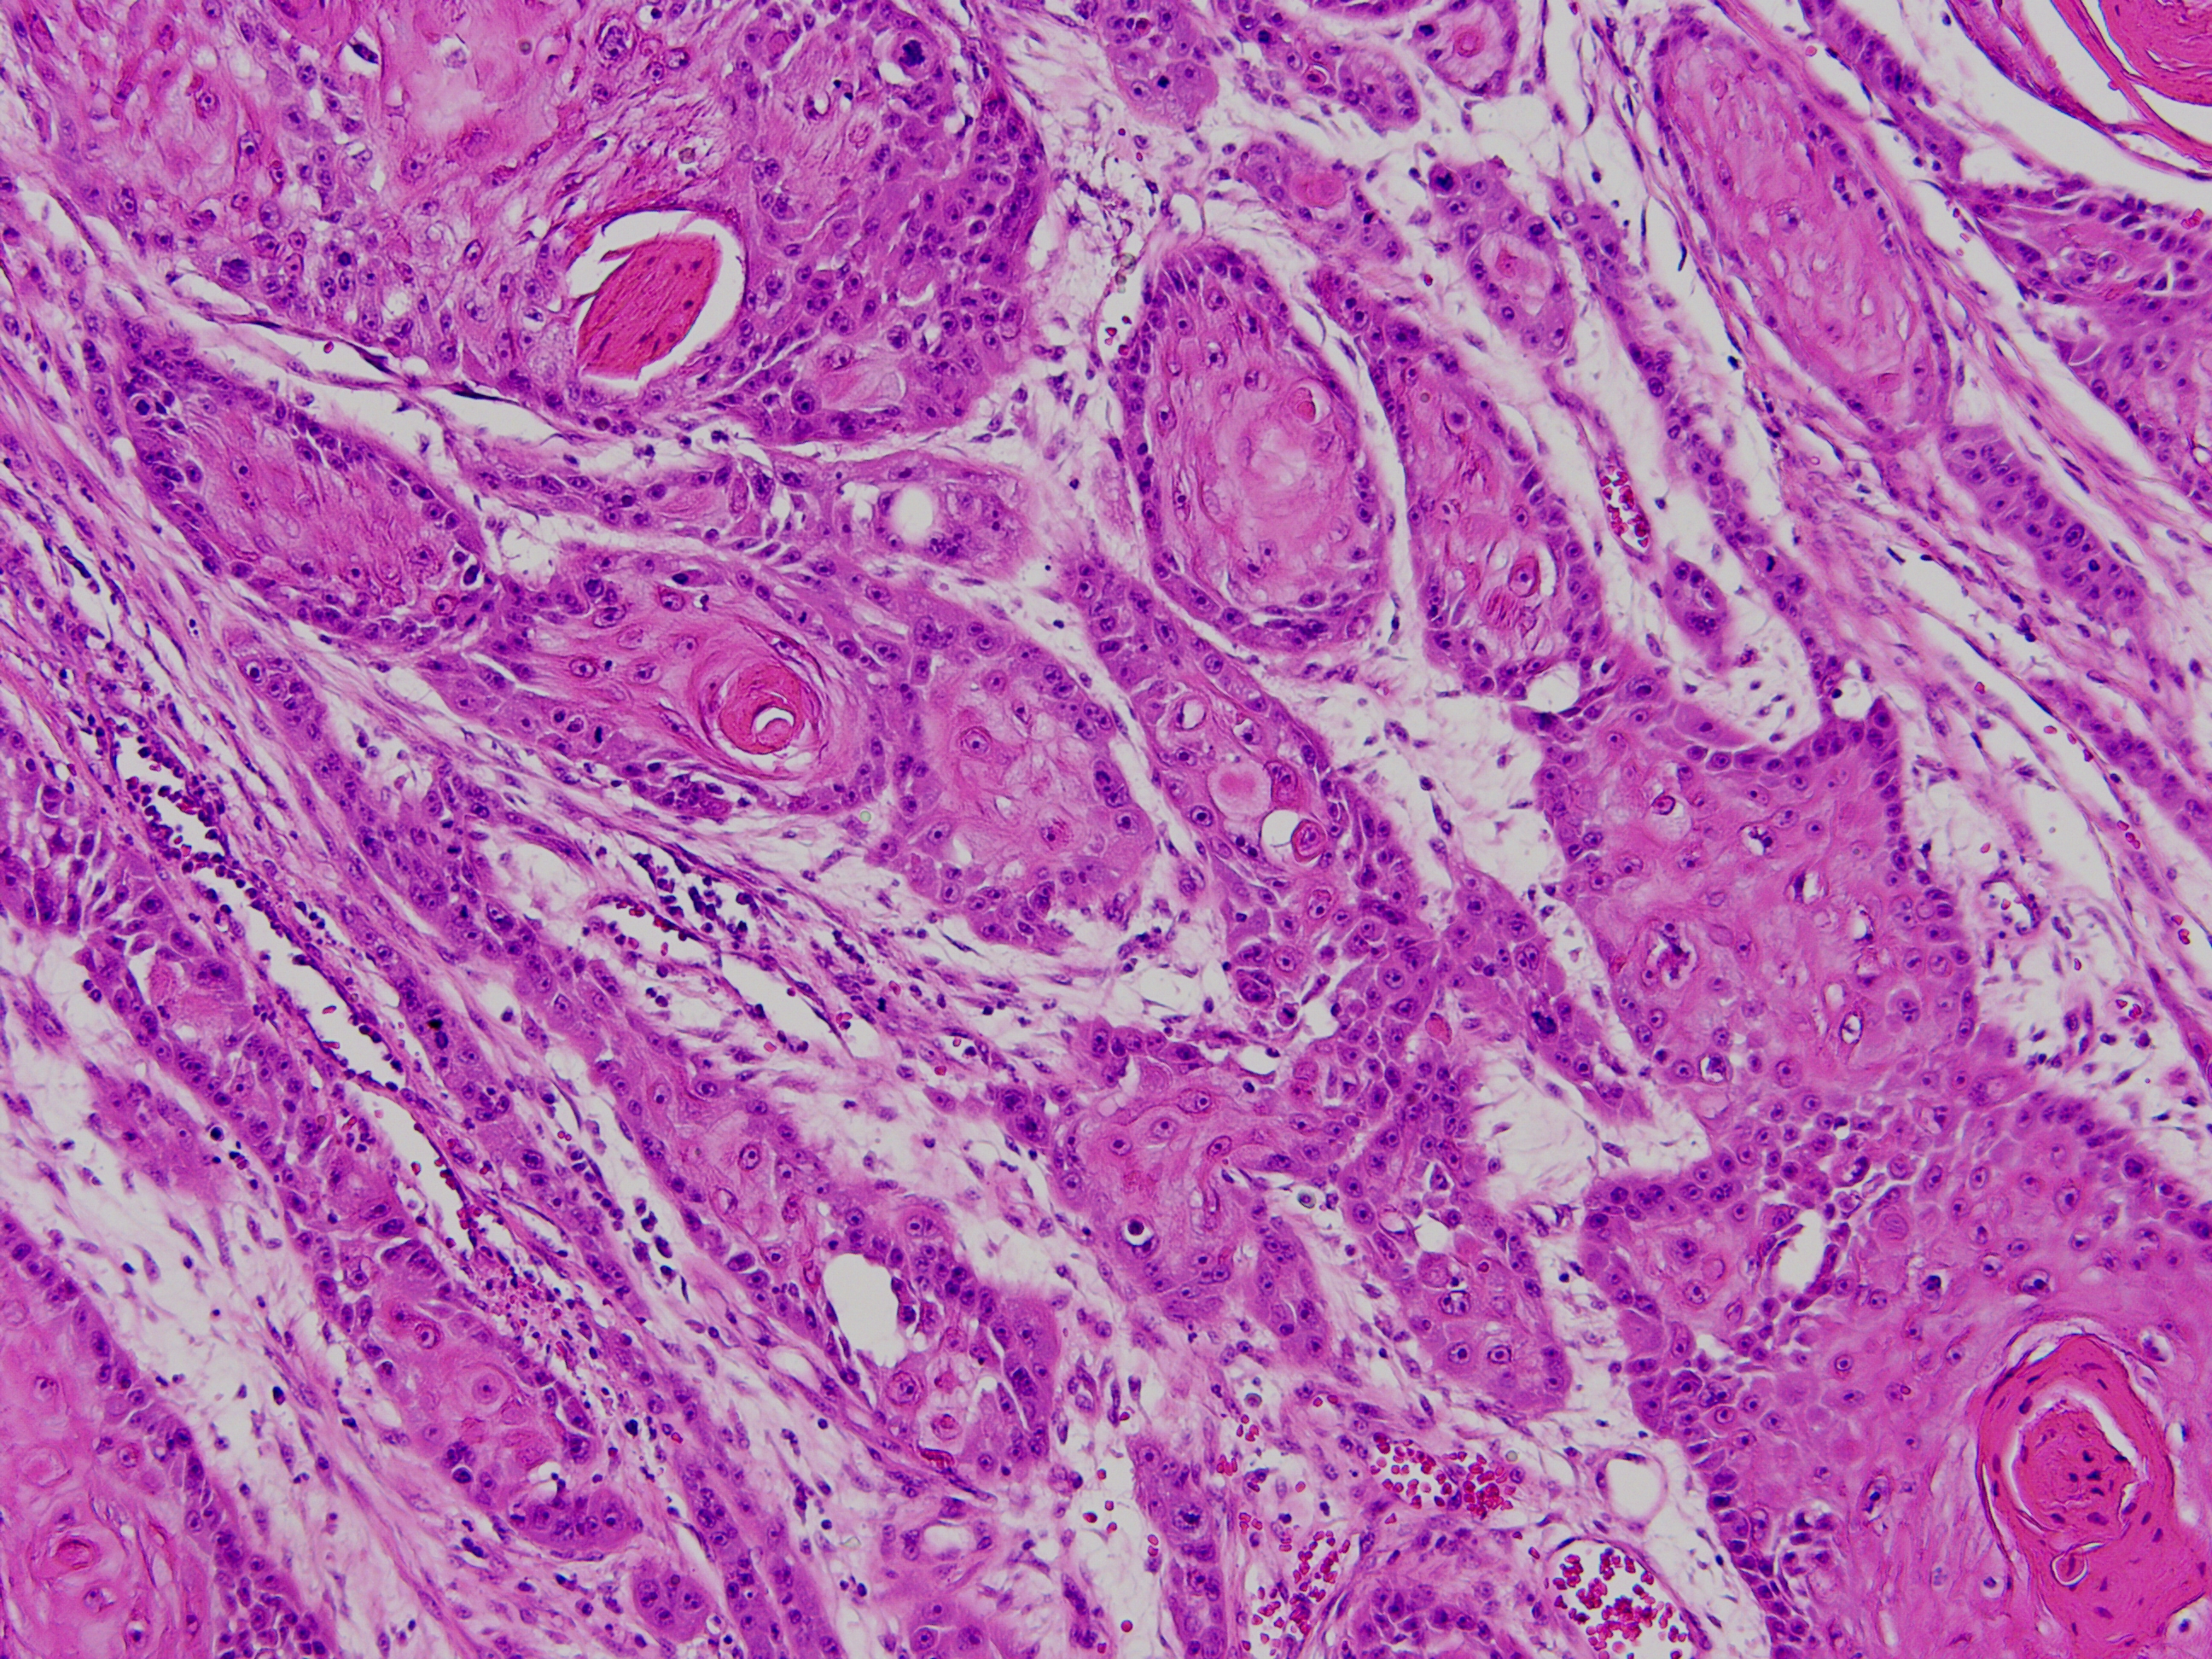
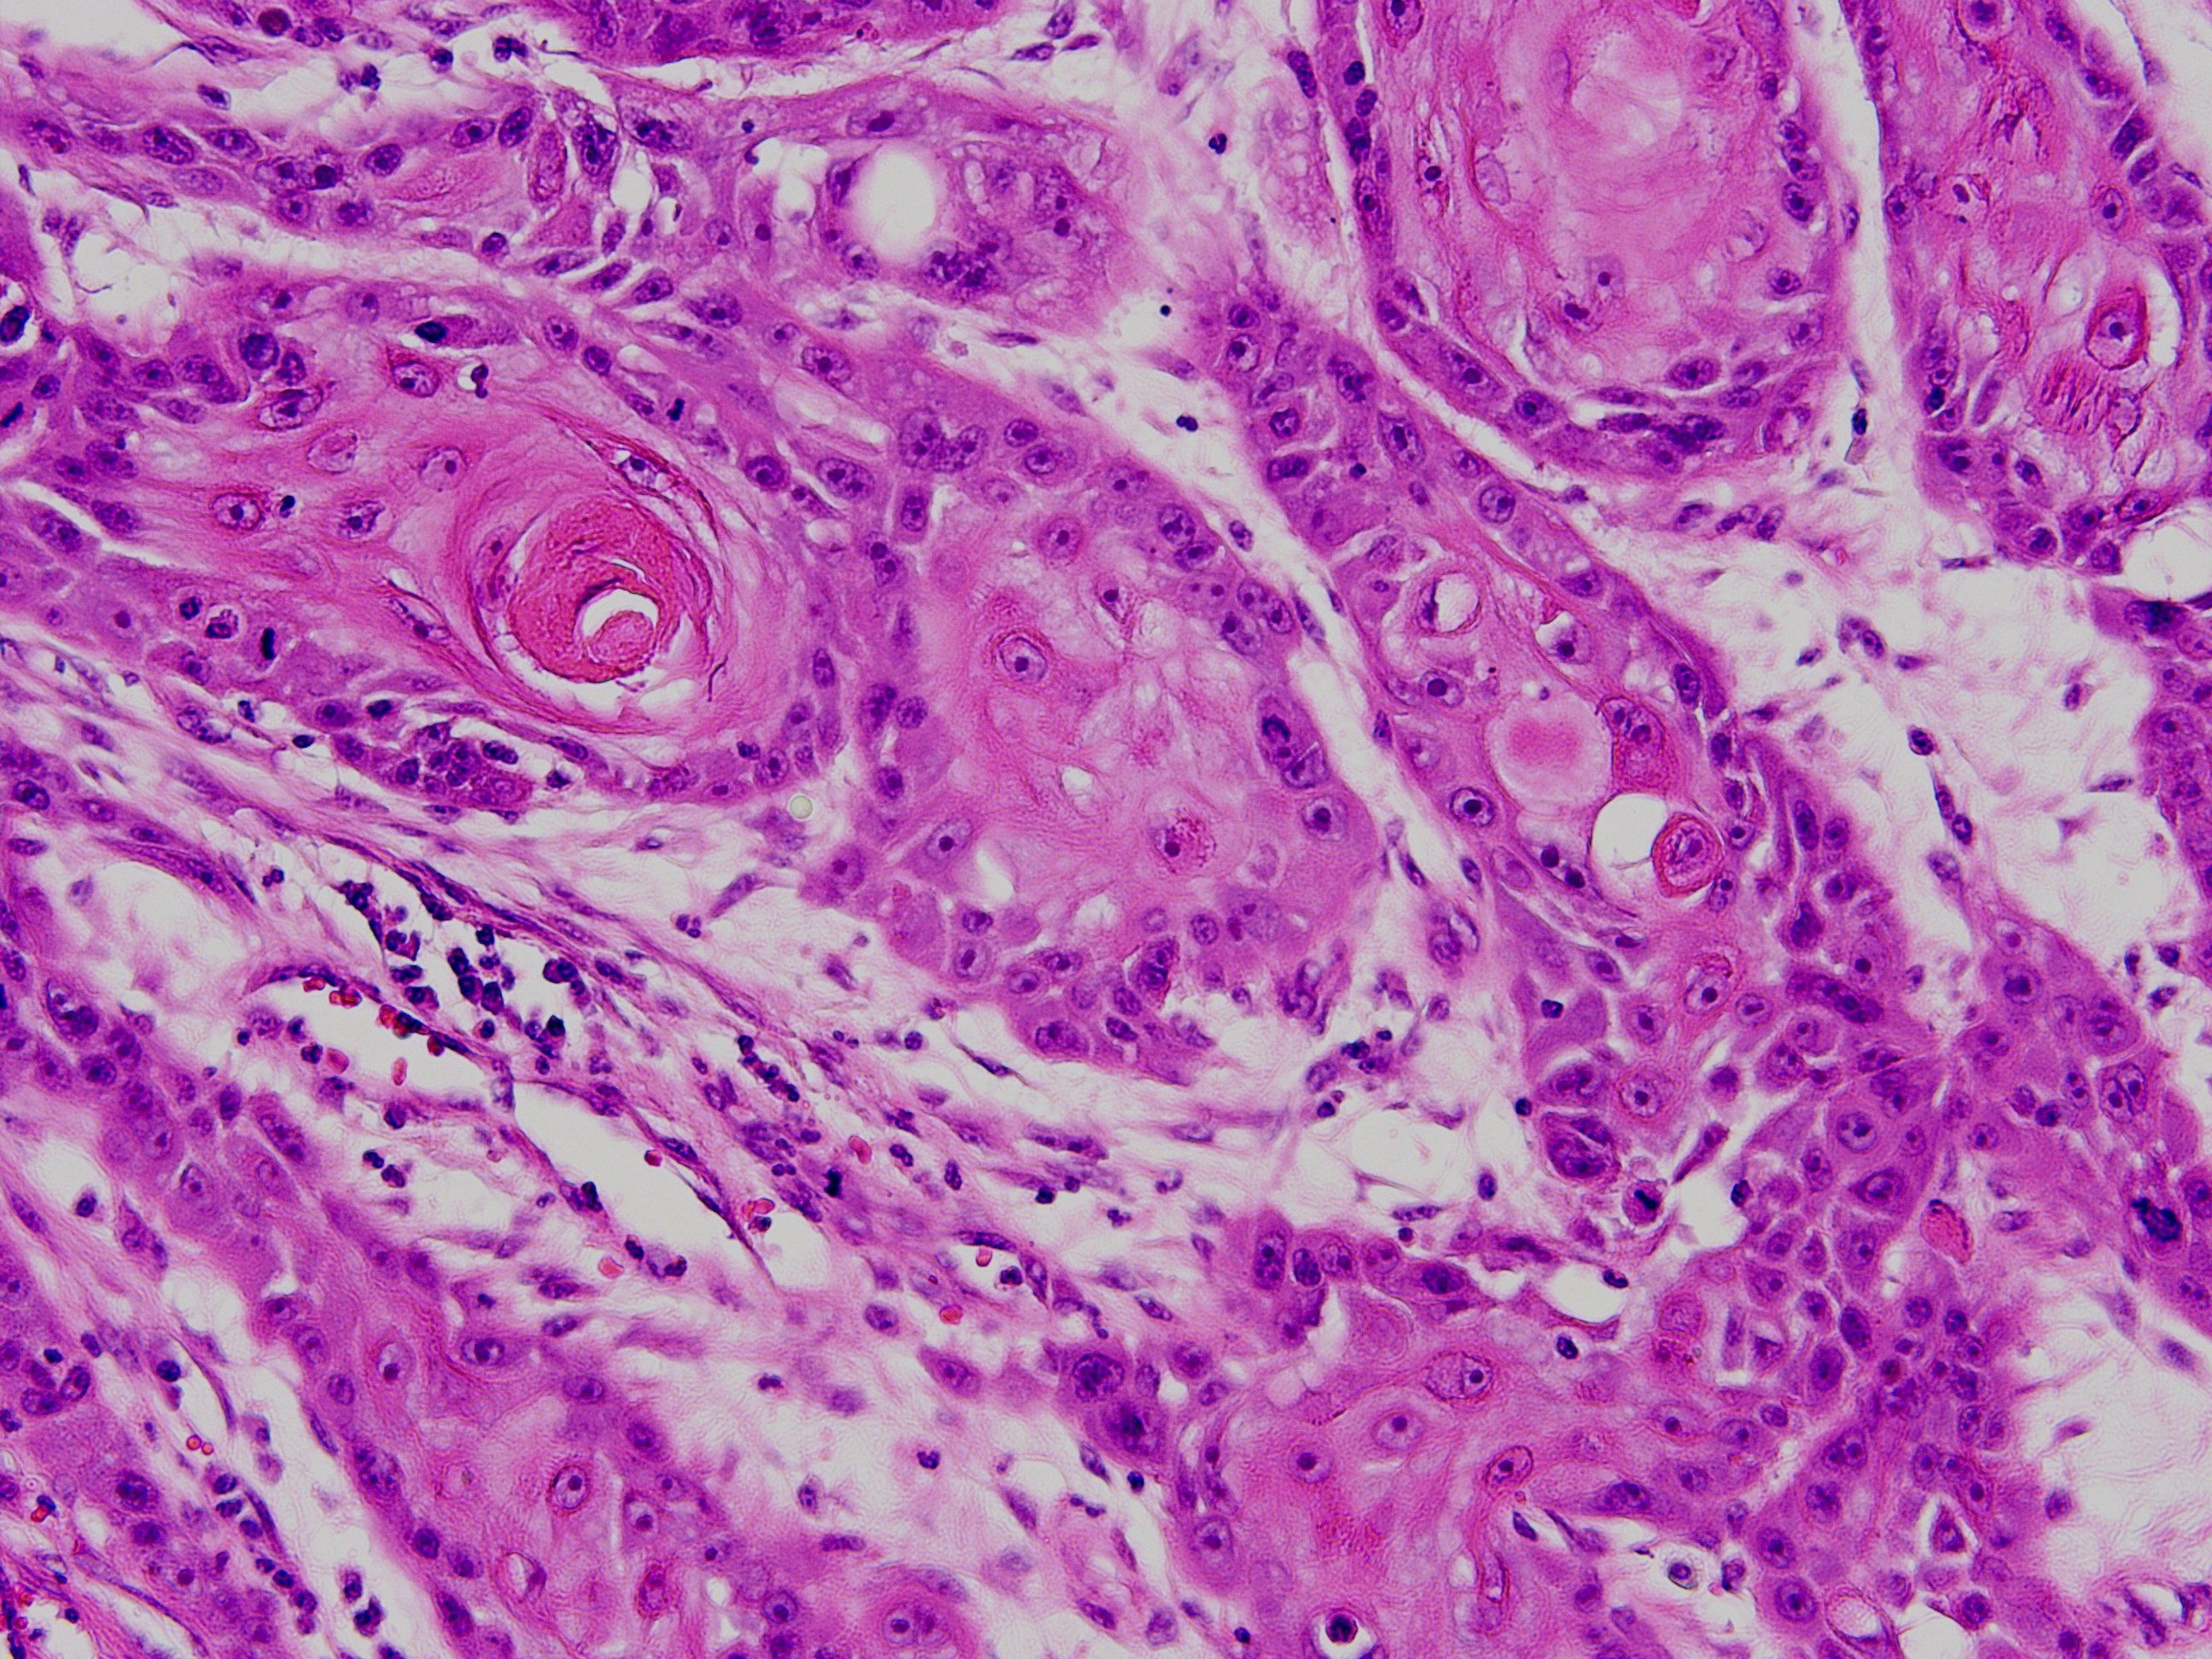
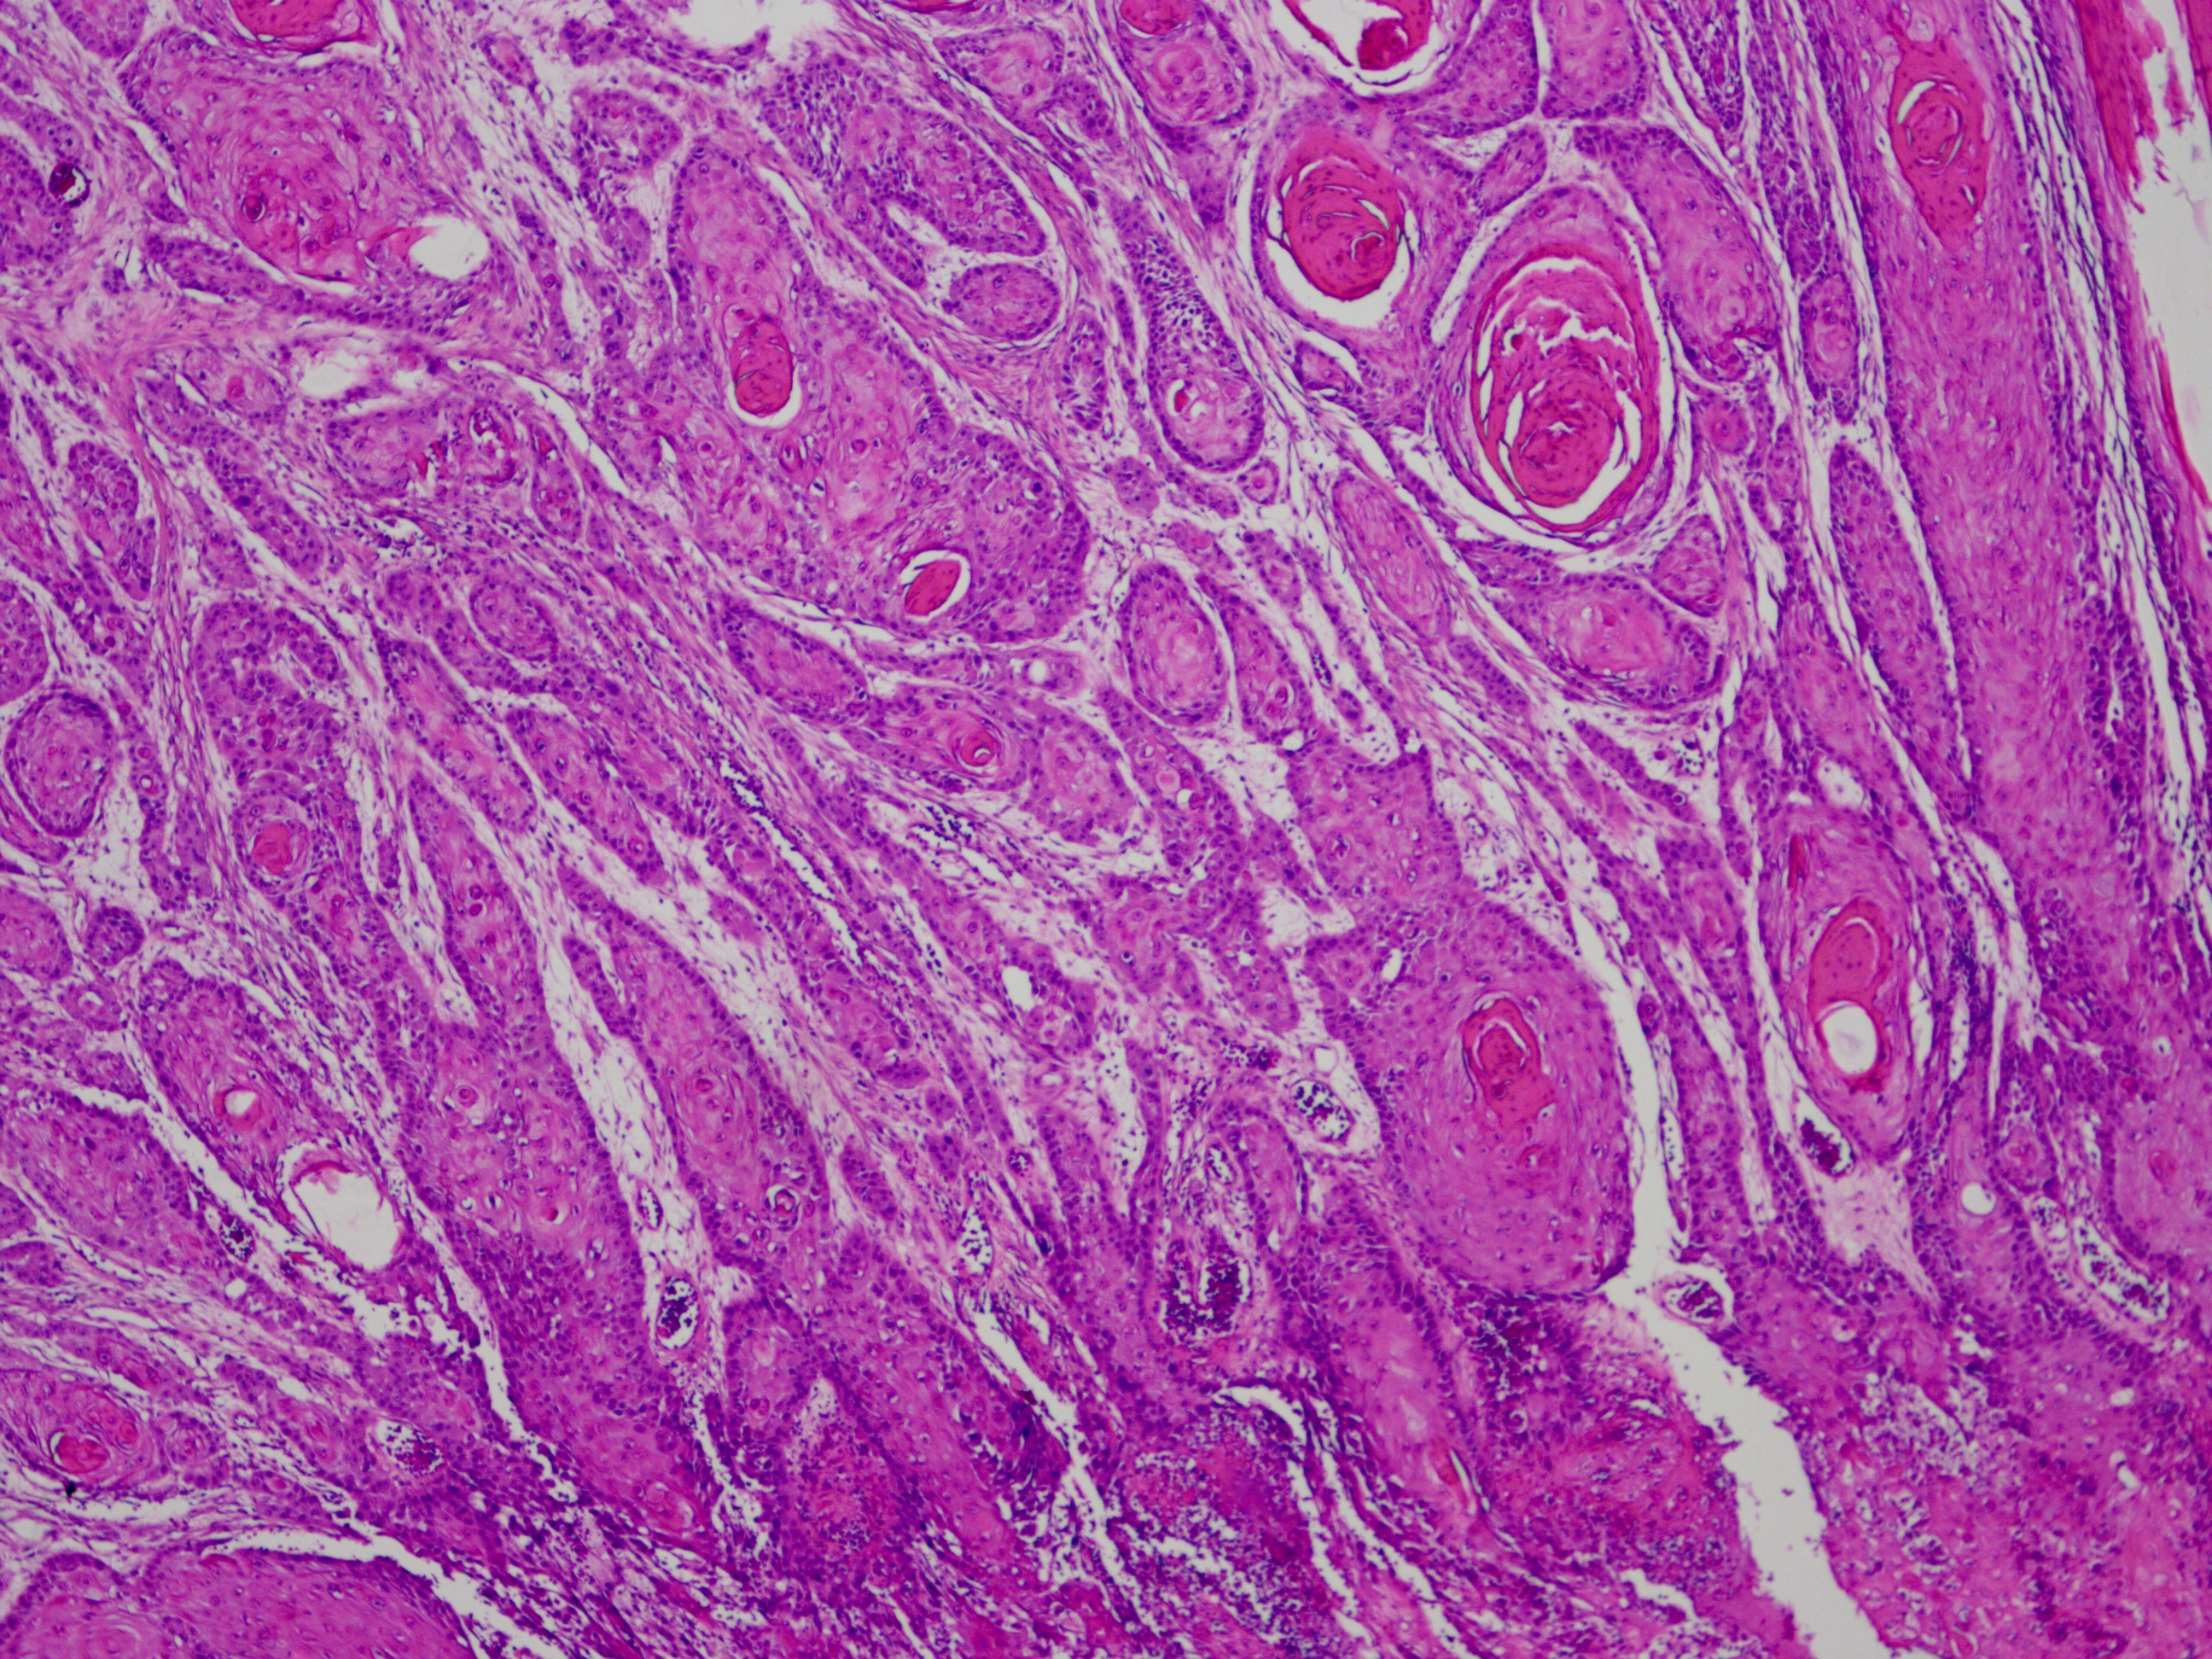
Light microscopy, hematoxylin and eosin stain, tissue from the gingiva or jaw. In view is the tumor core at ×100, ×200 and ×40, in that order.
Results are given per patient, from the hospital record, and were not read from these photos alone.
The tumor was diagnosed as well differentiated oral squamous cell carcinoma. No evidence of perineural invasion, vascular invasion or lymph node metastasis is recorded. The record gives the resection margin as negative.